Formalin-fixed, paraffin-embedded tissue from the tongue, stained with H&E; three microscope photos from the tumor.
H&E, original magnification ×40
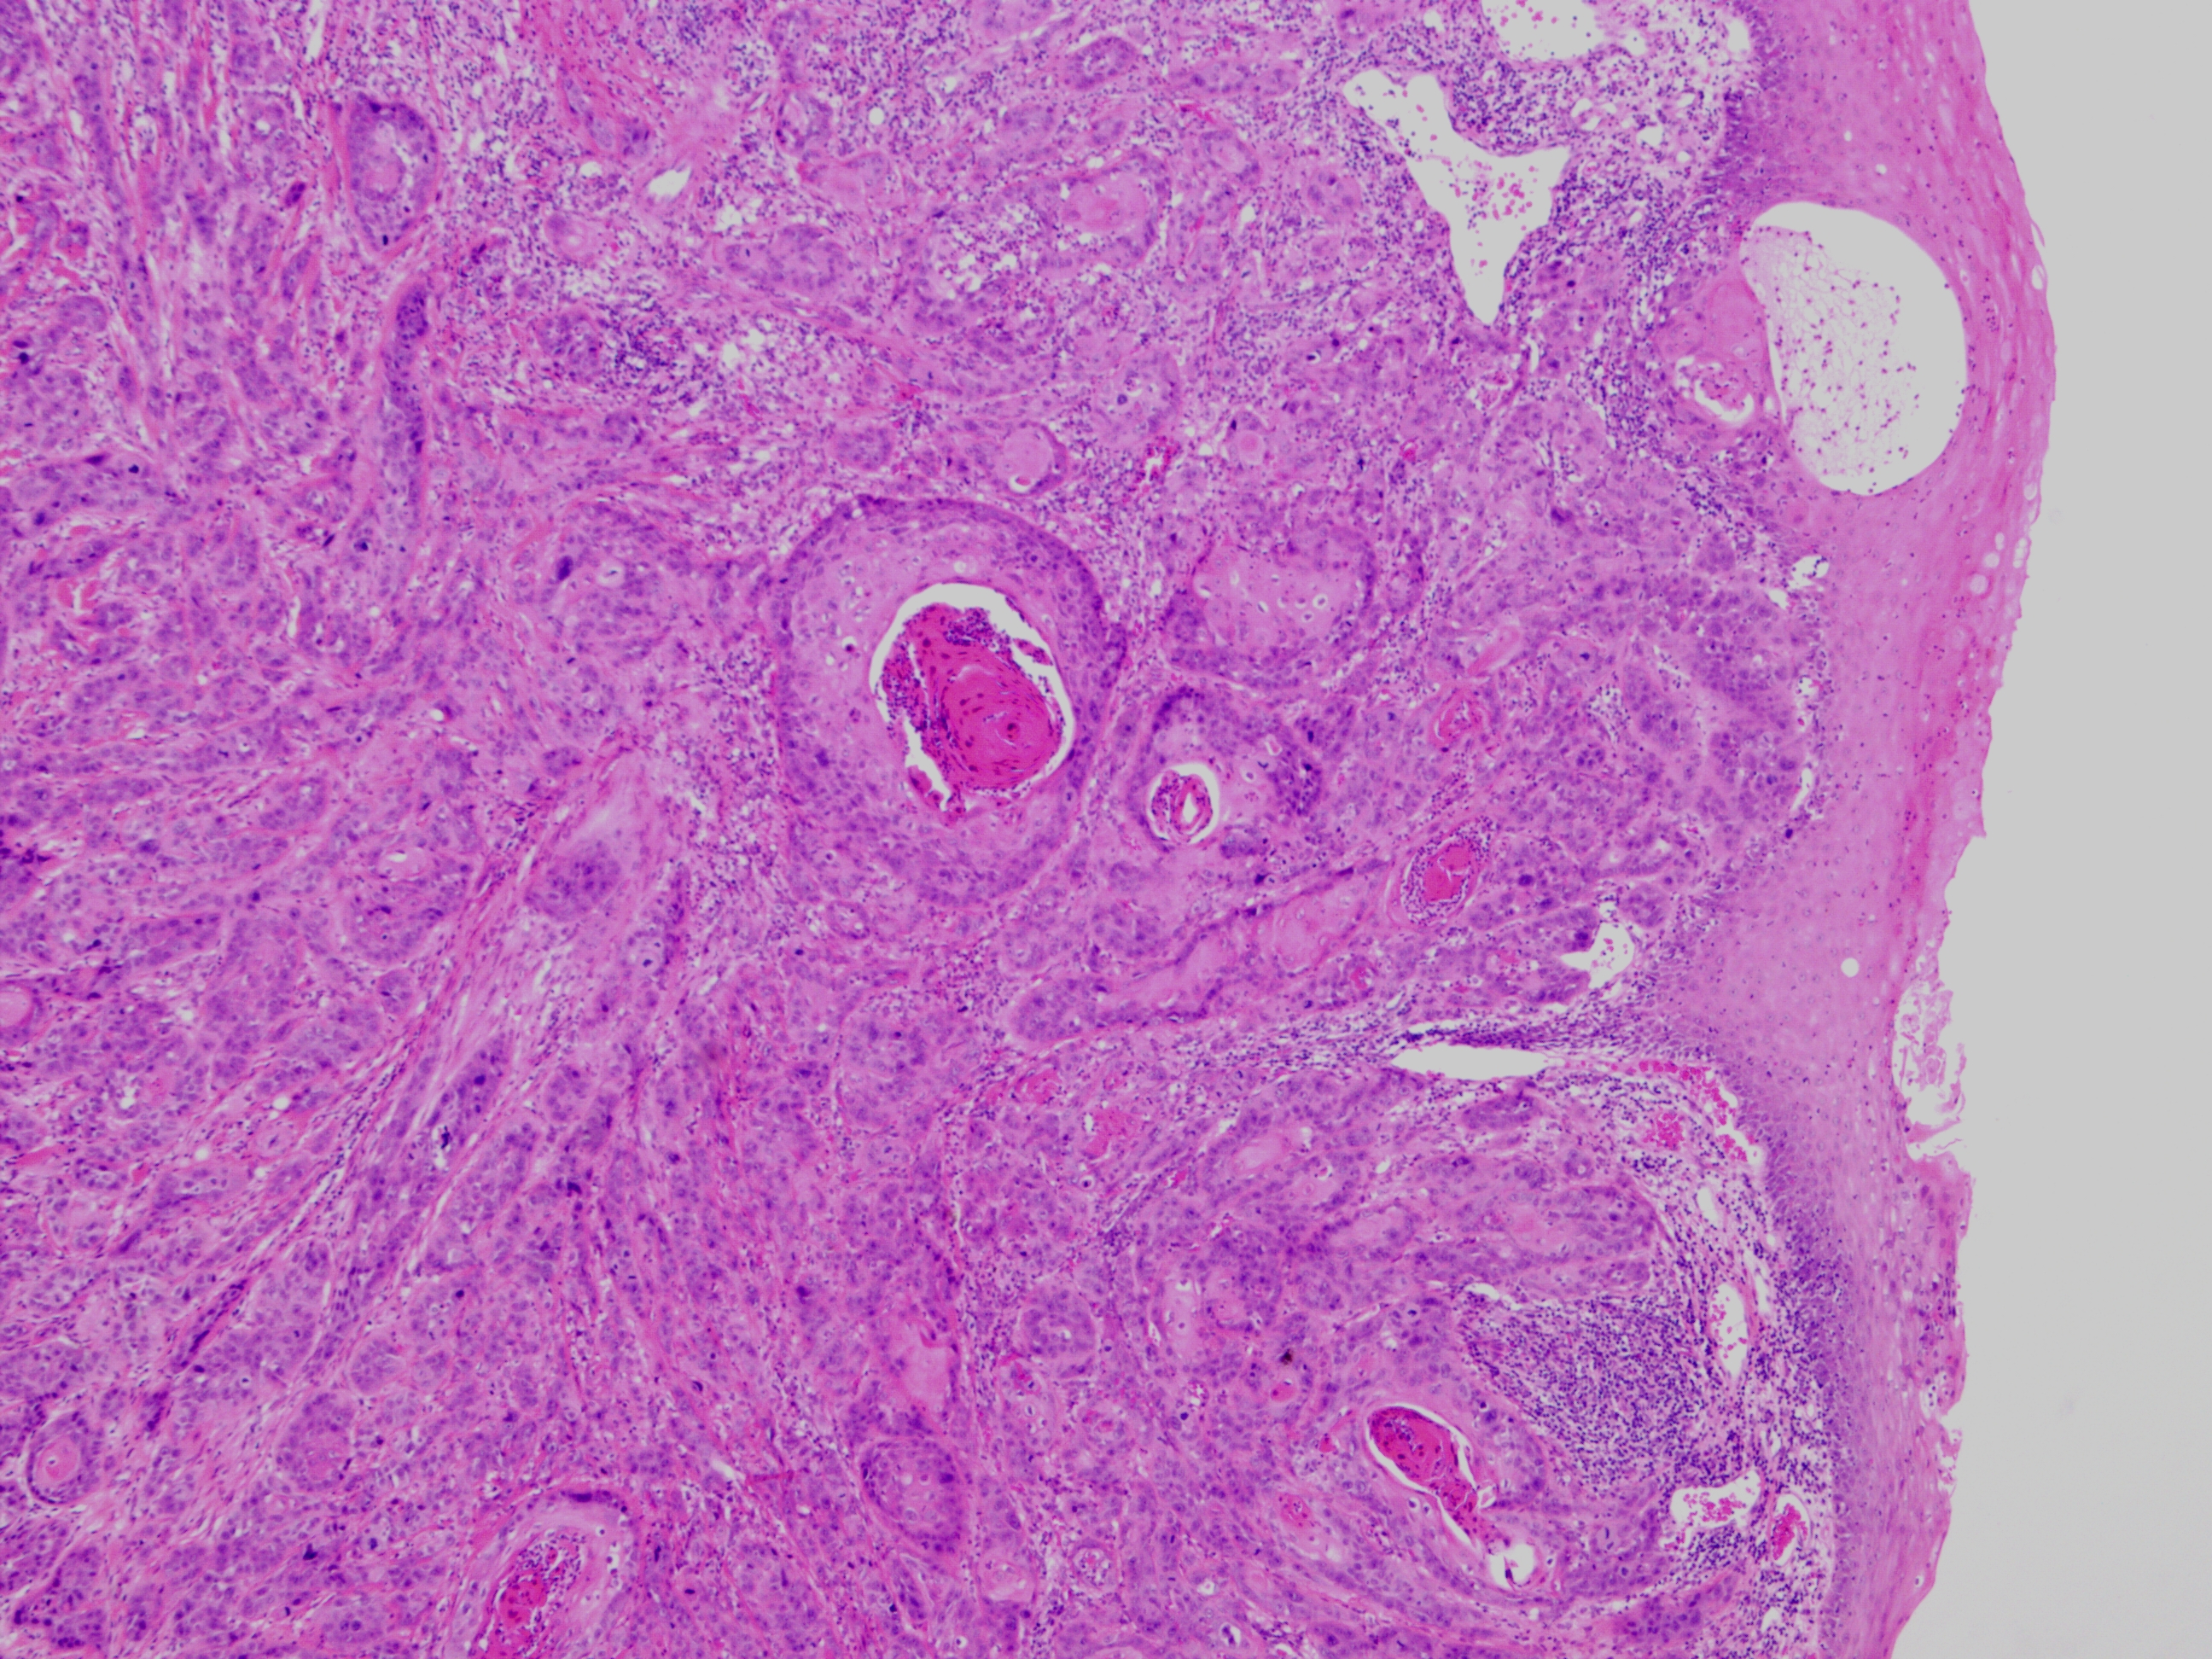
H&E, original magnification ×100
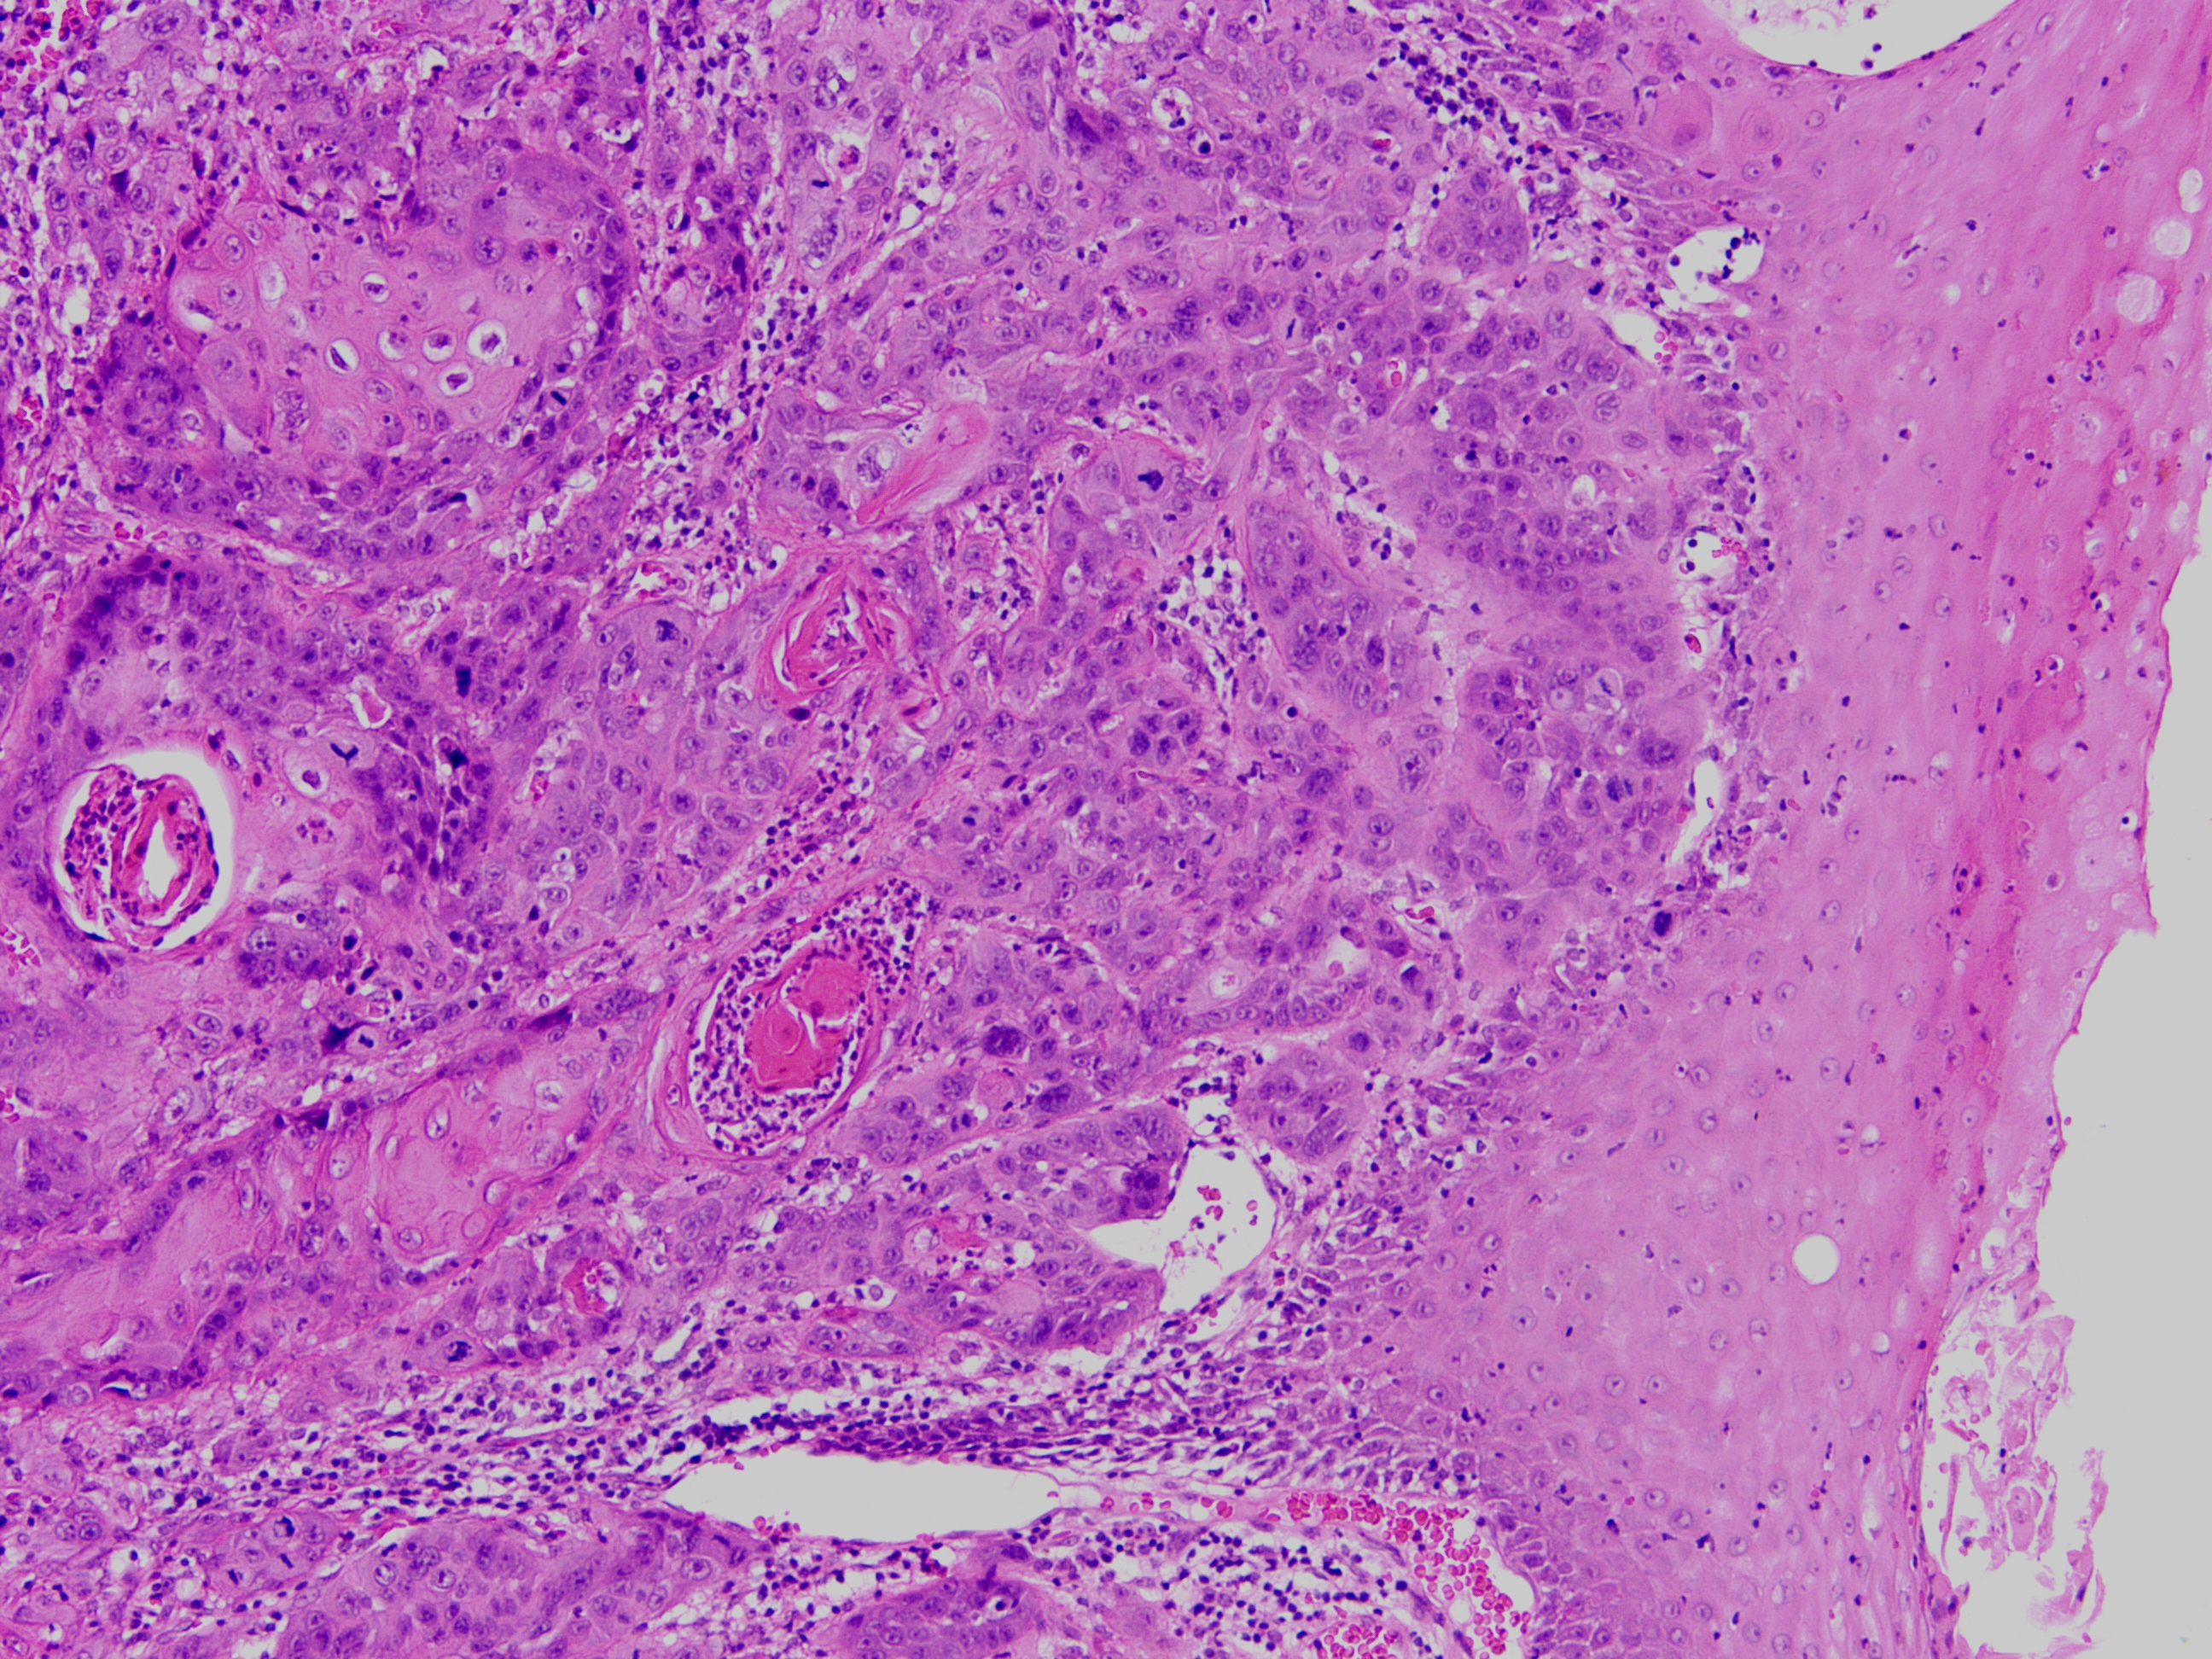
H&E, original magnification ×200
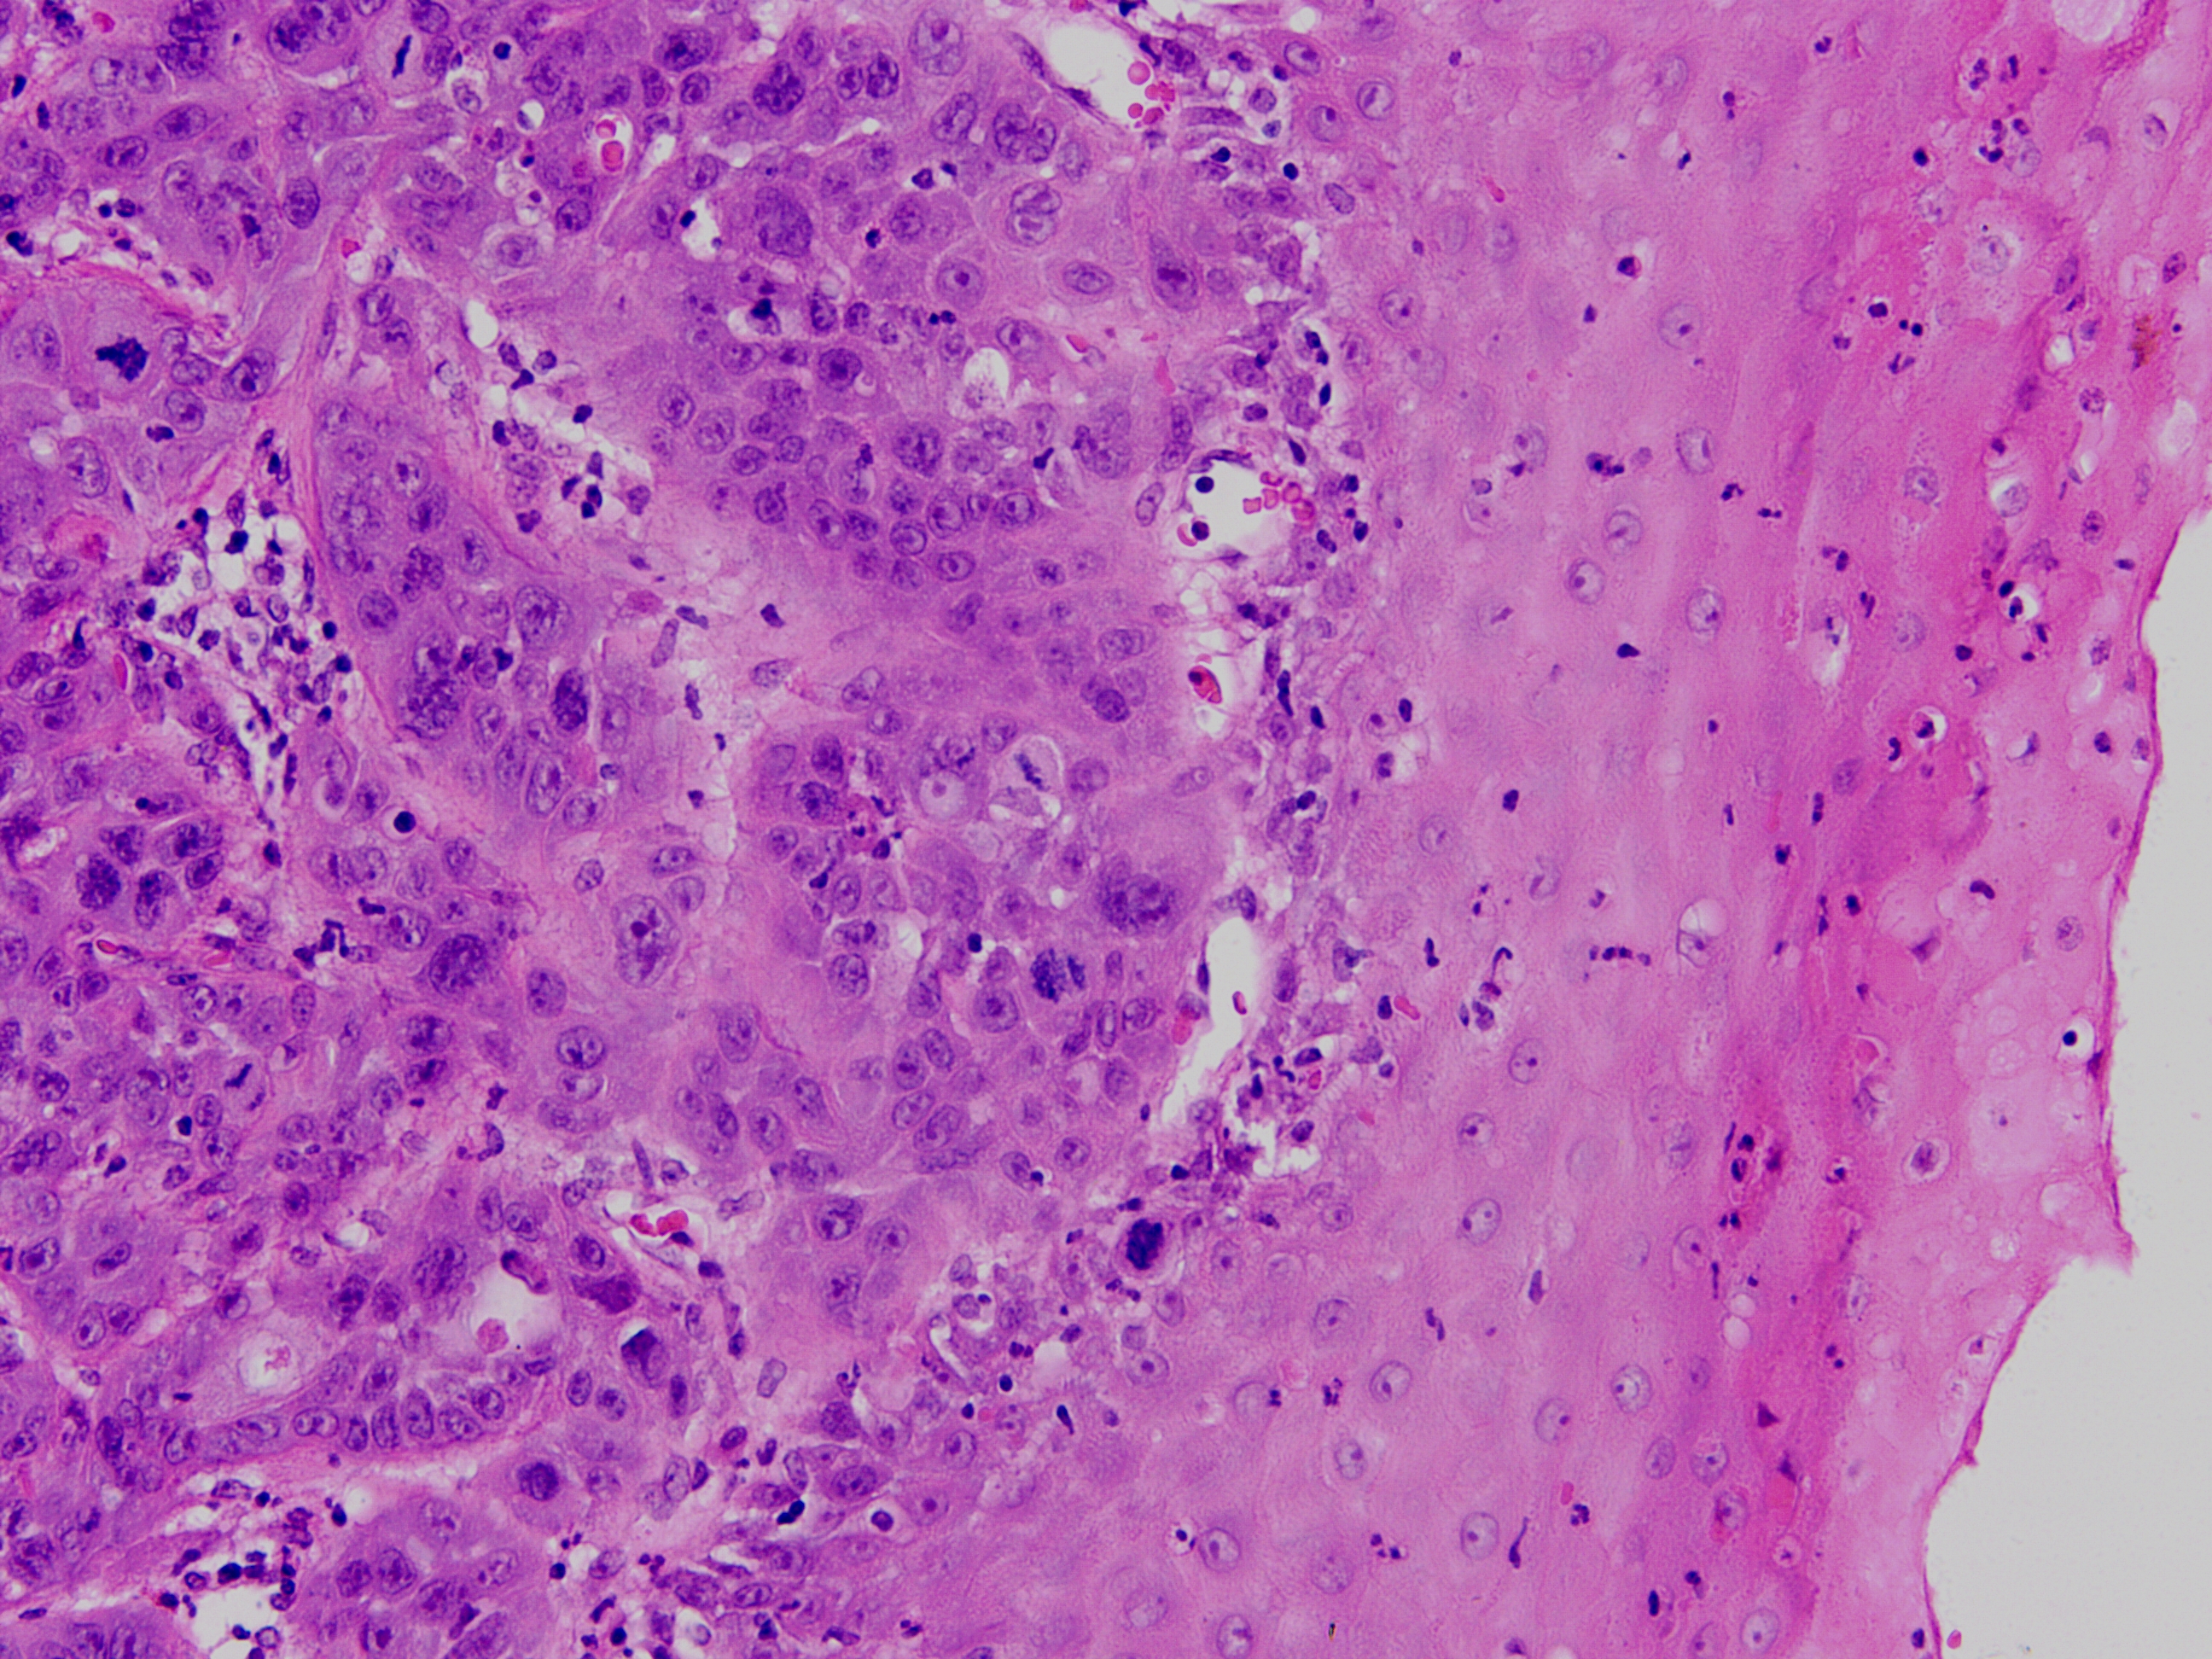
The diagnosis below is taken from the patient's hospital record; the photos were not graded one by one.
Diagnosis: oral squamous cell carcinoma
Histologic grade: moderately differentiated